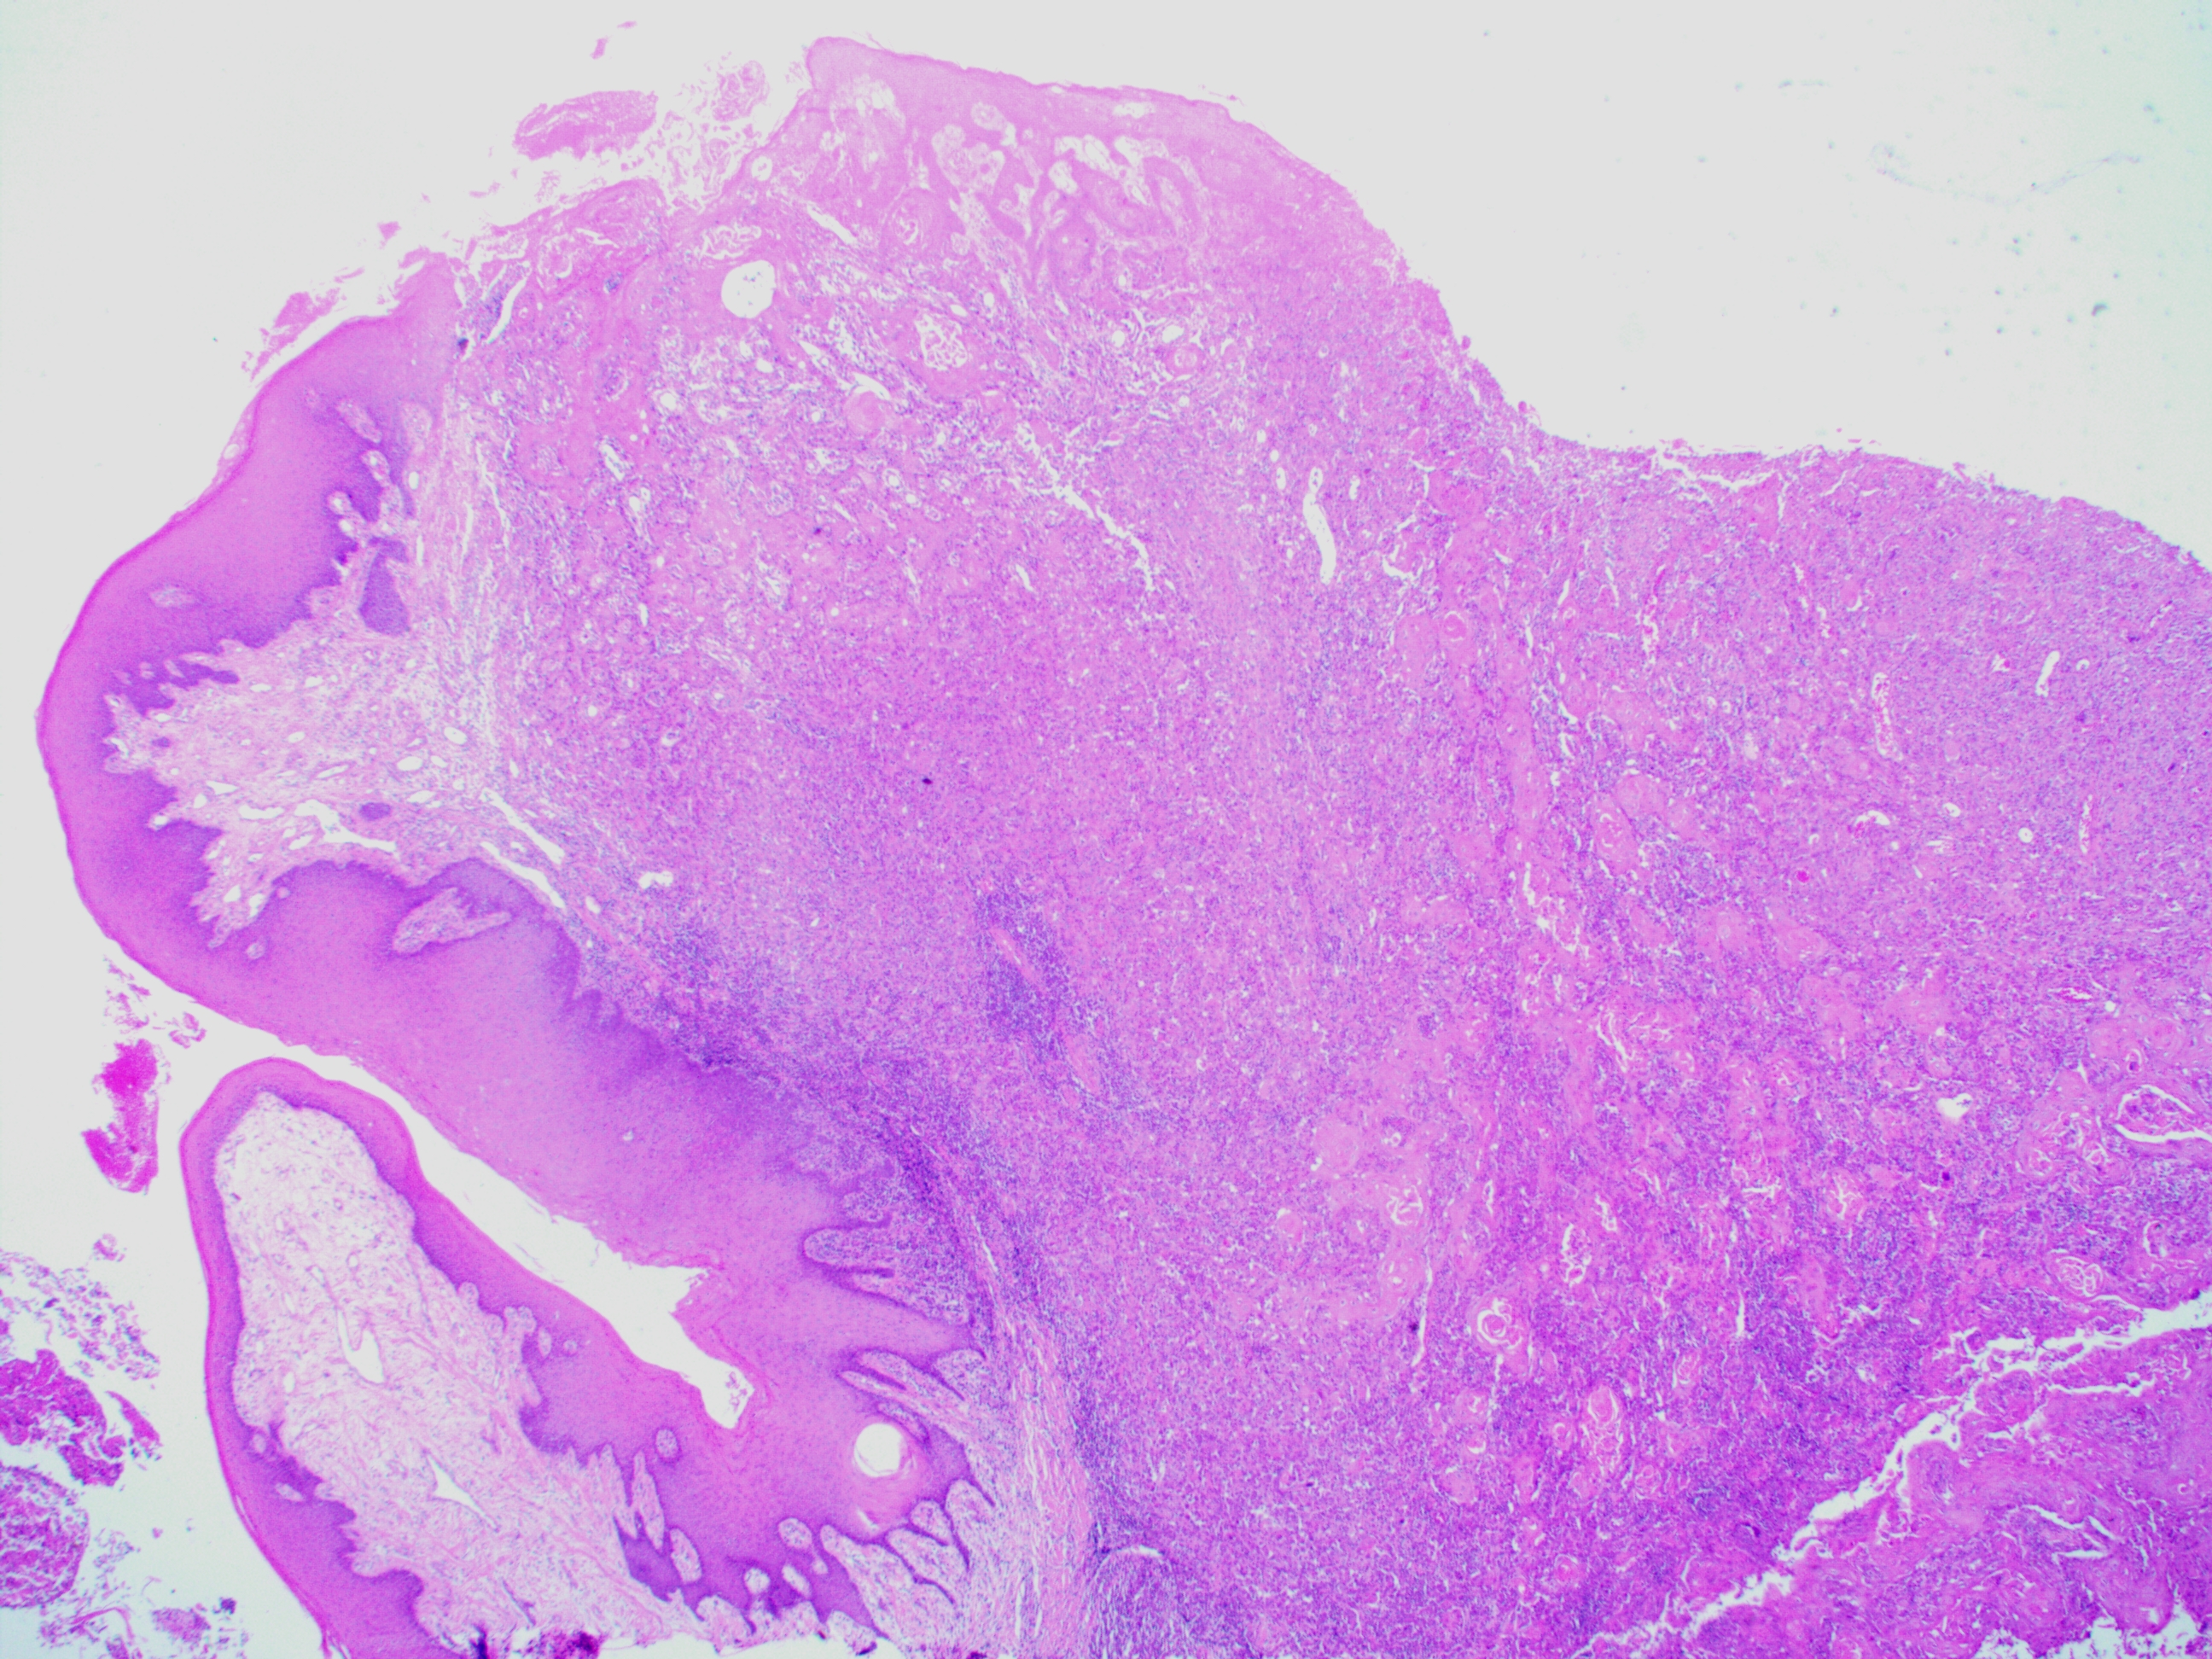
Image 1: H&E stain, original magnification ×20.
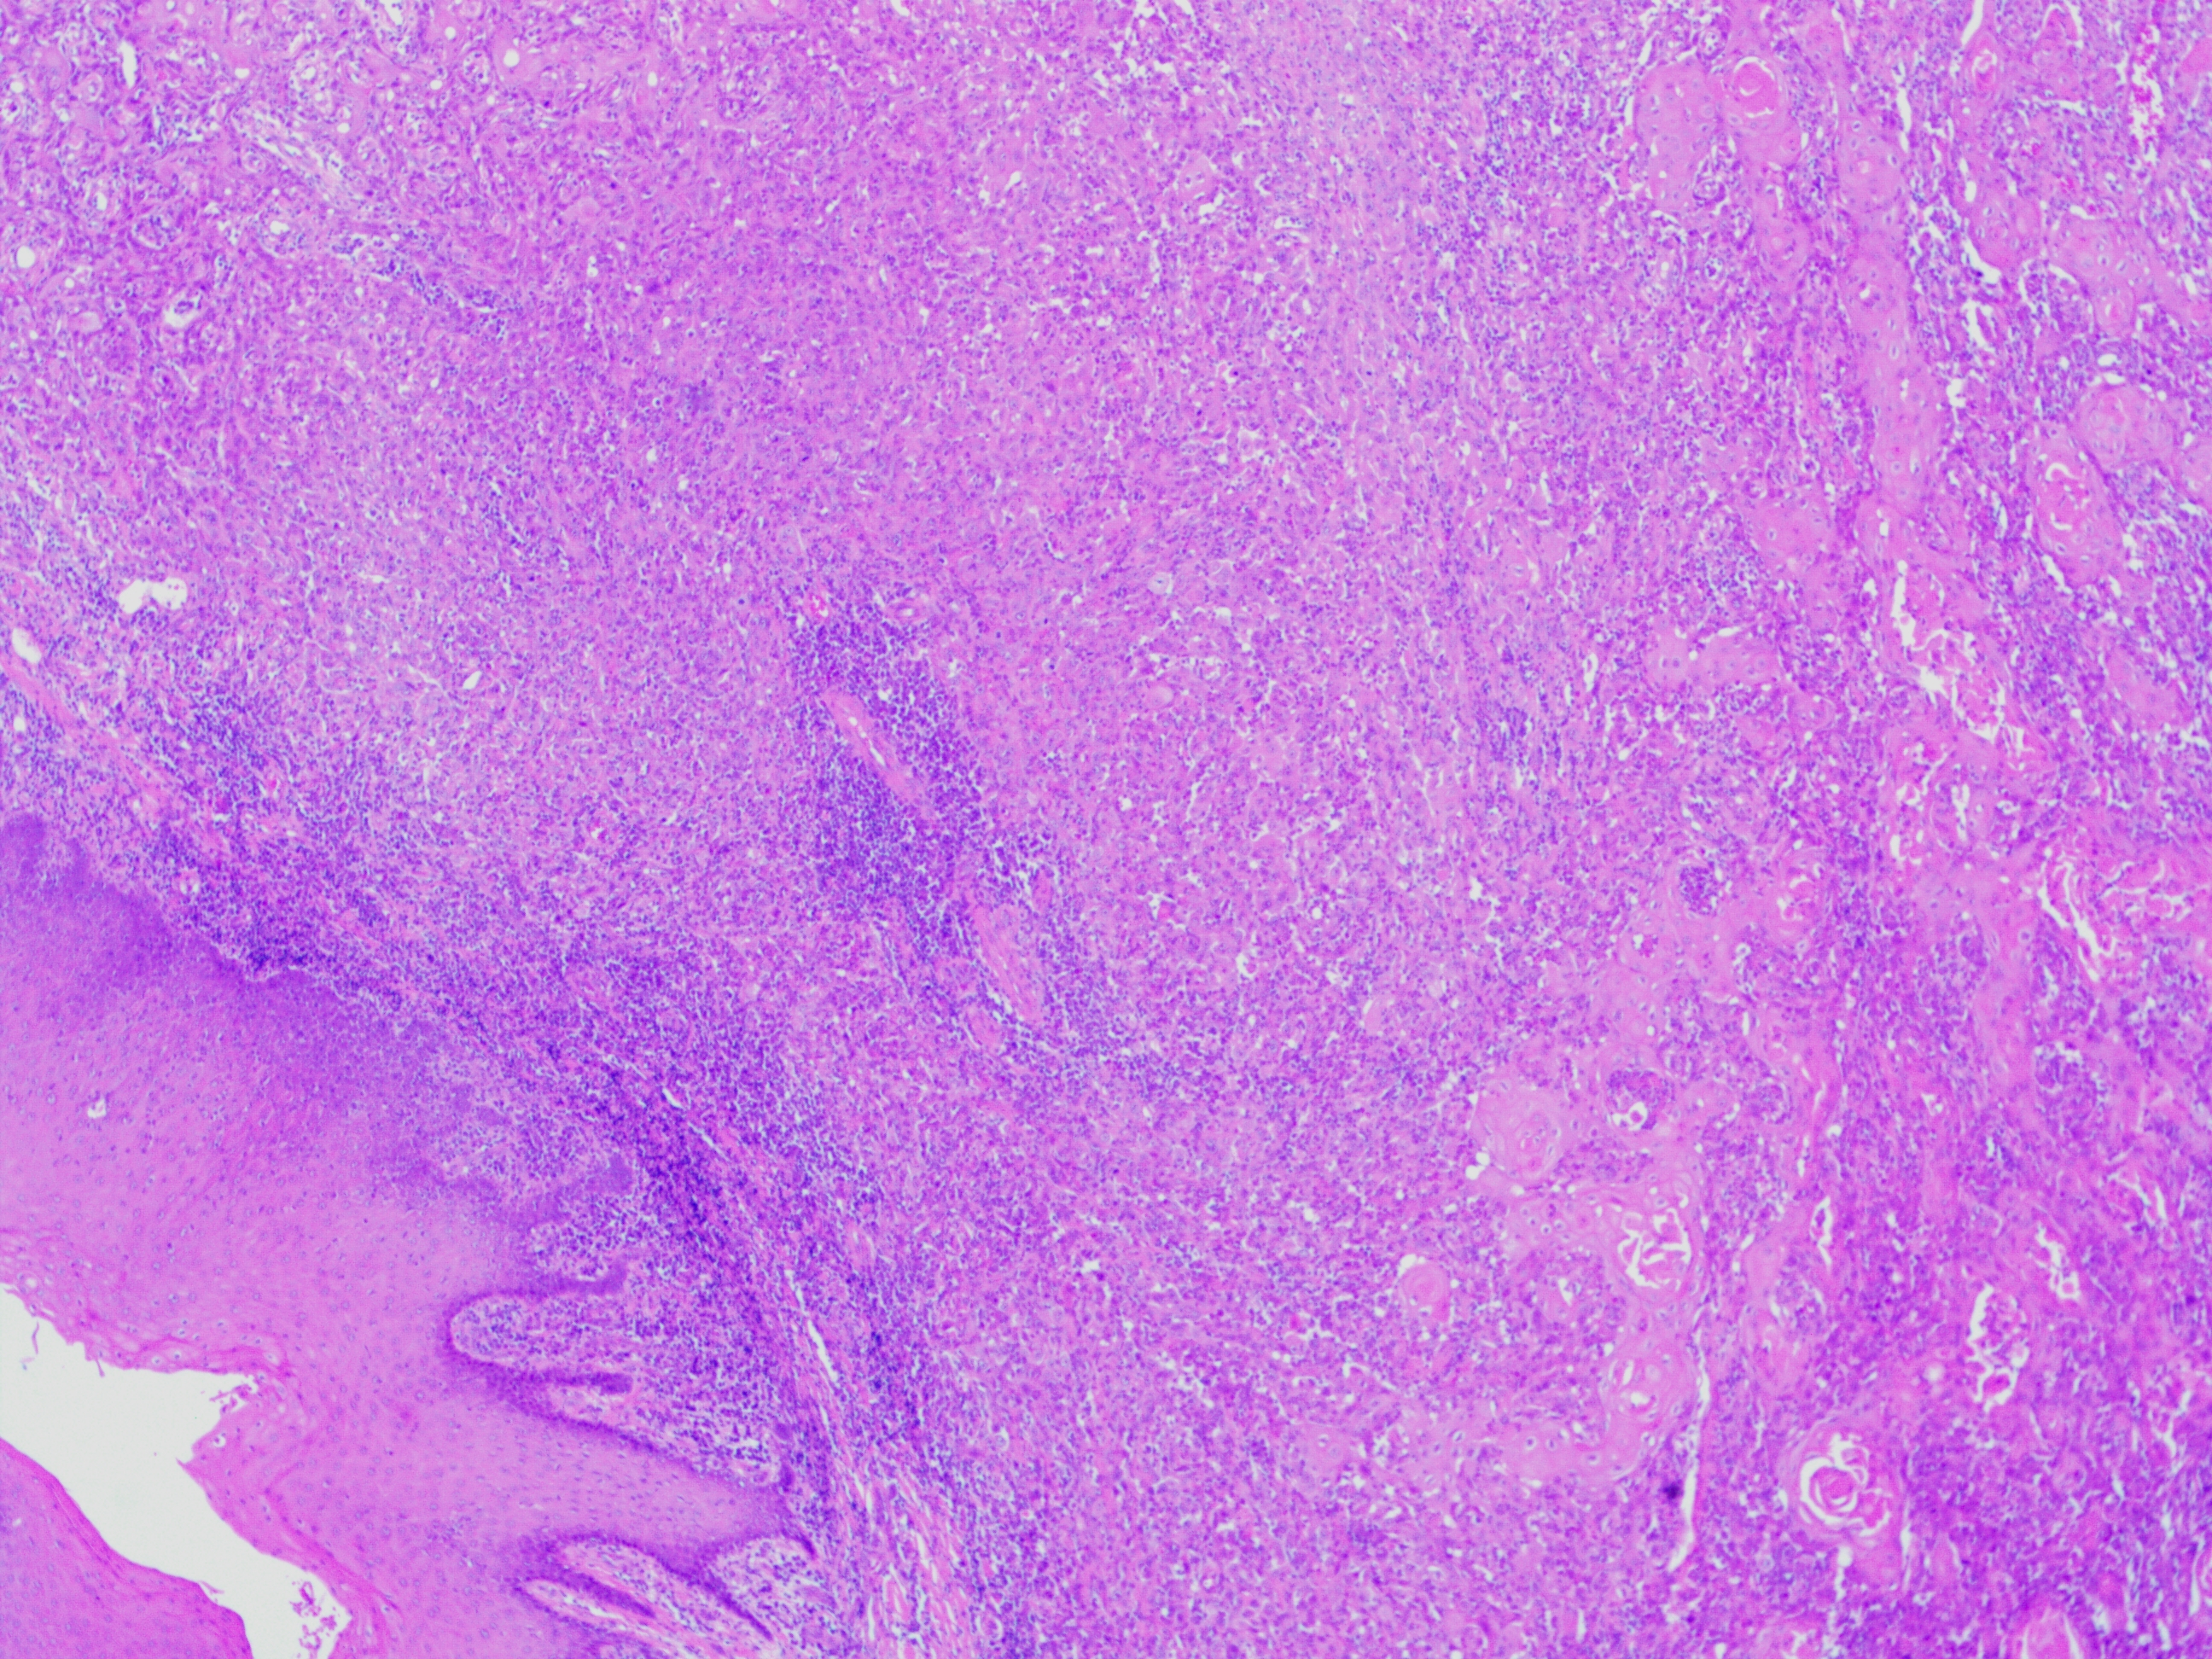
Image 2: H&E stain, original magnification ×40.
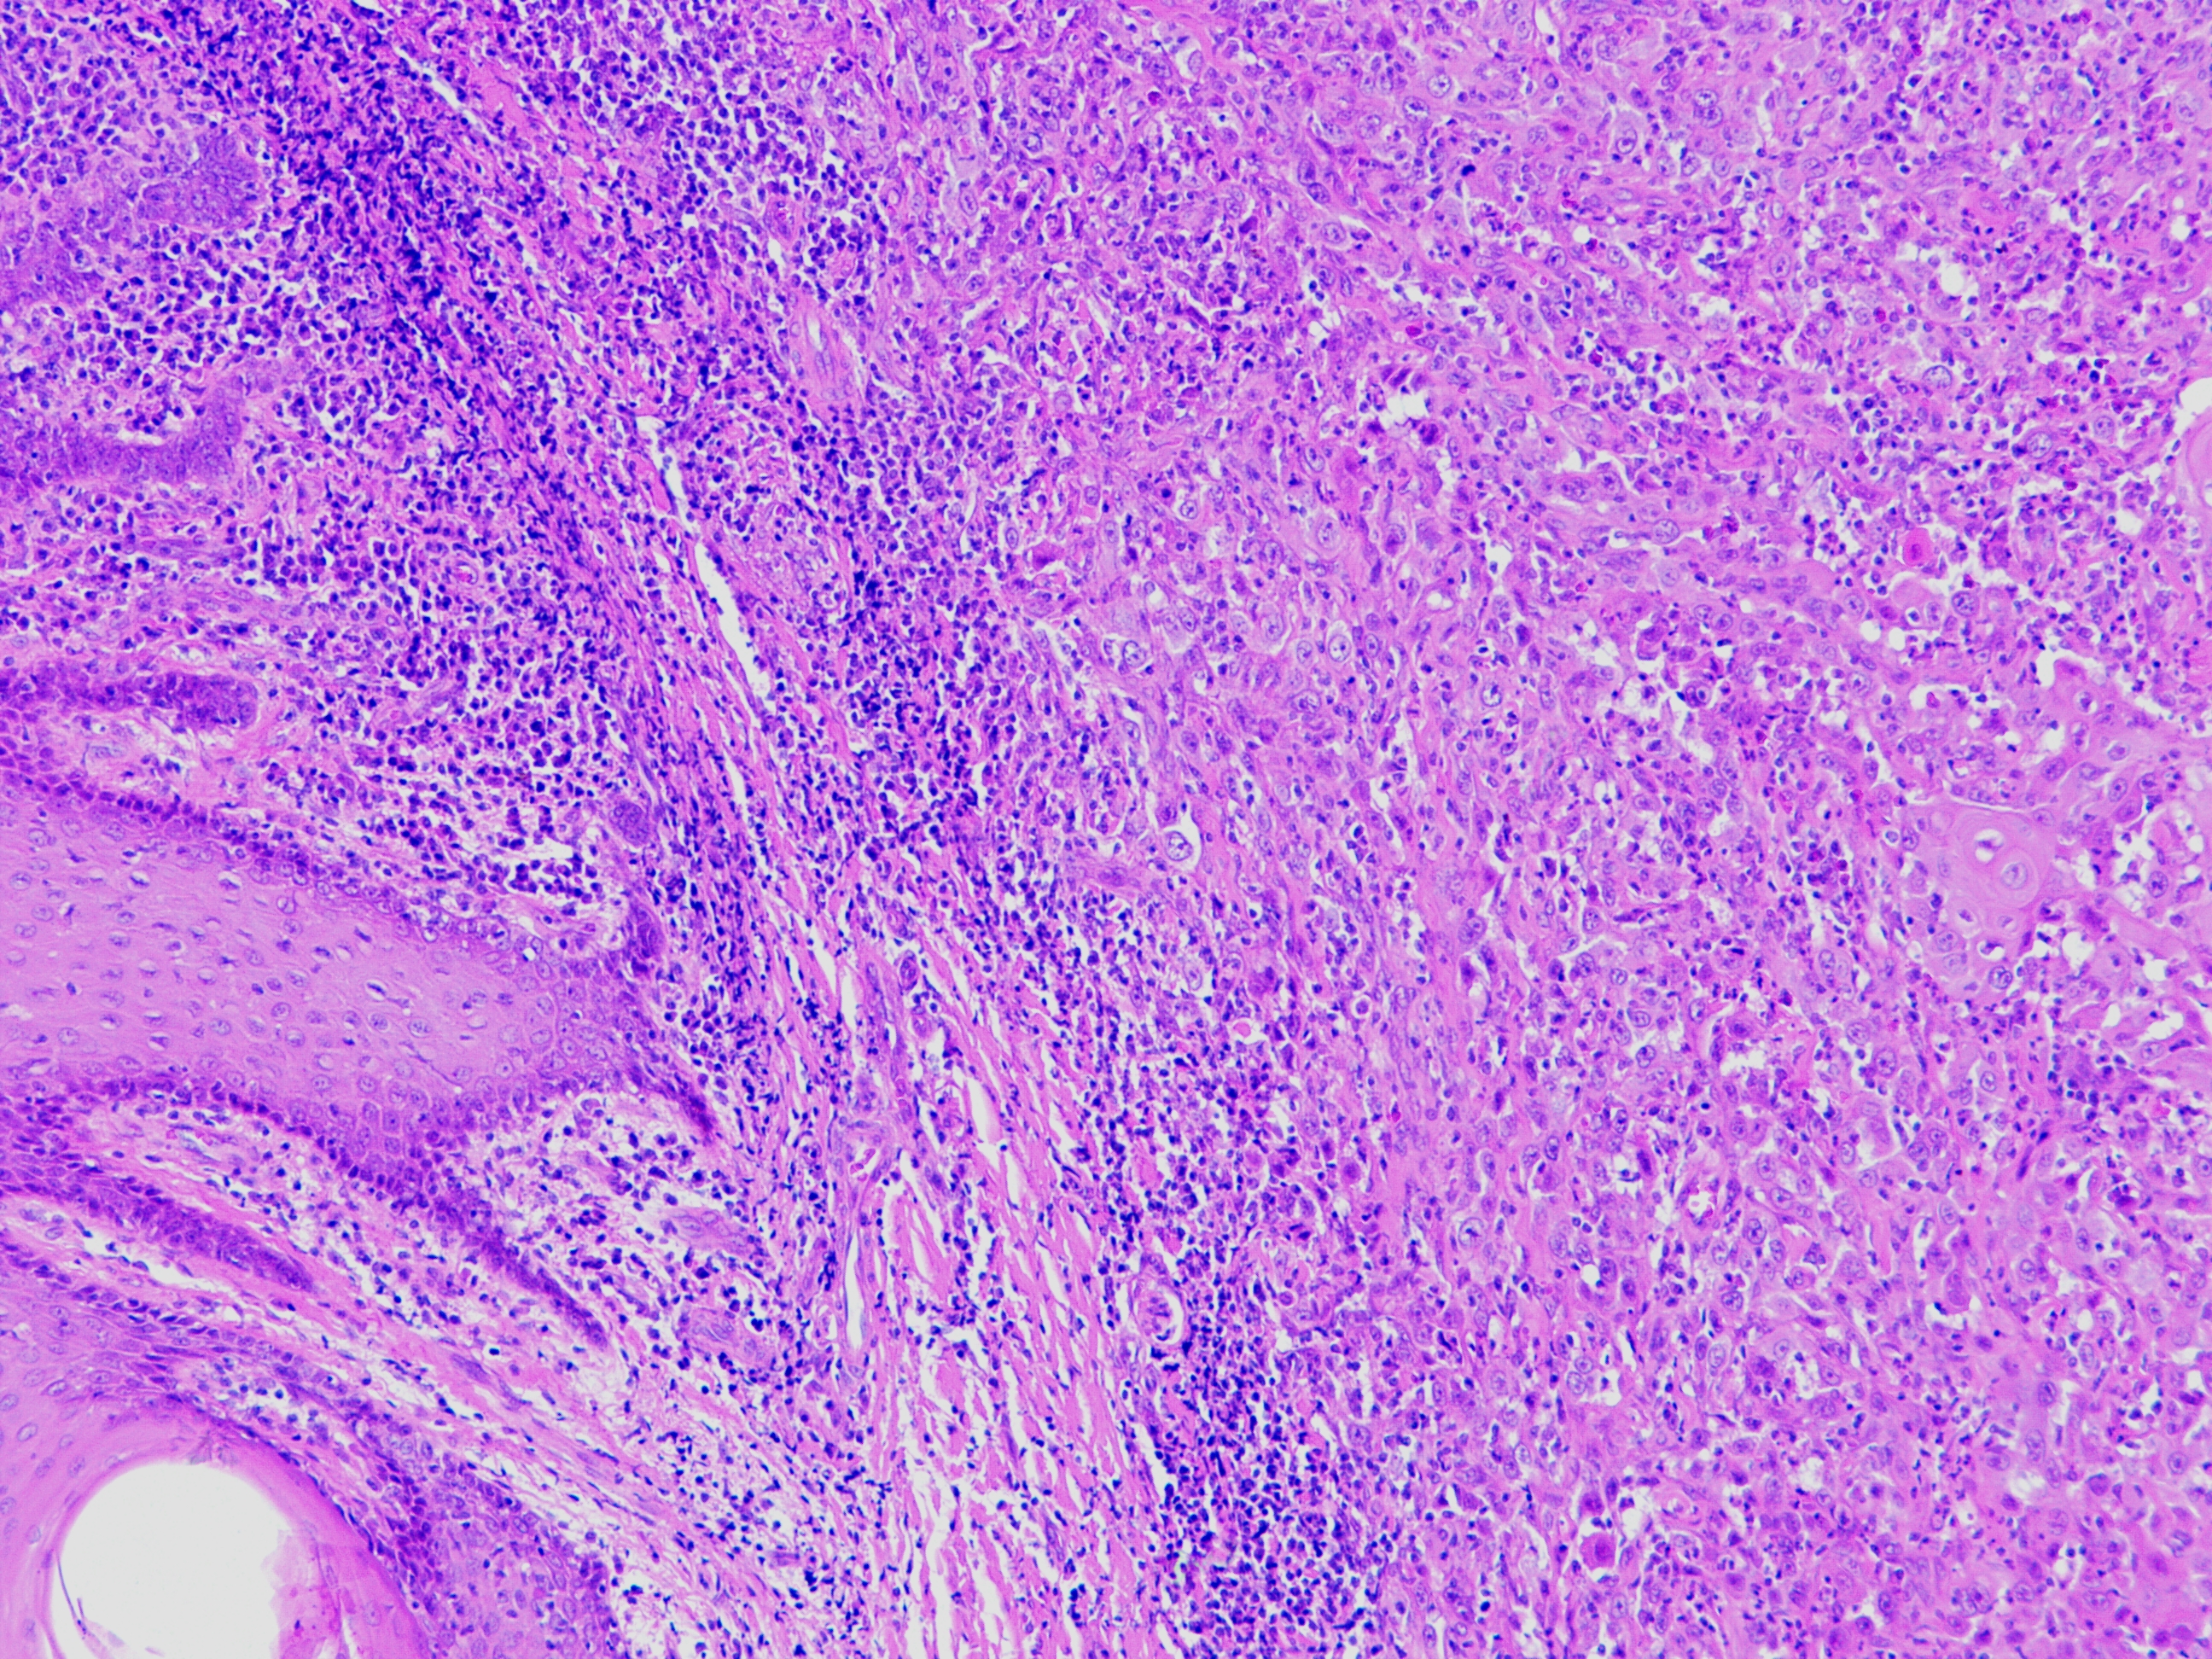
Image 3: H&E stain, original magnification ×100.
Three views of one area: a lesion removed from the gingiva or jaw, stained with H&E, showing the tumor.
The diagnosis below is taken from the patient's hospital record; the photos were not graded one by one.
The diagnosis is moderately differentiated squamous cell carcinoma (G2).